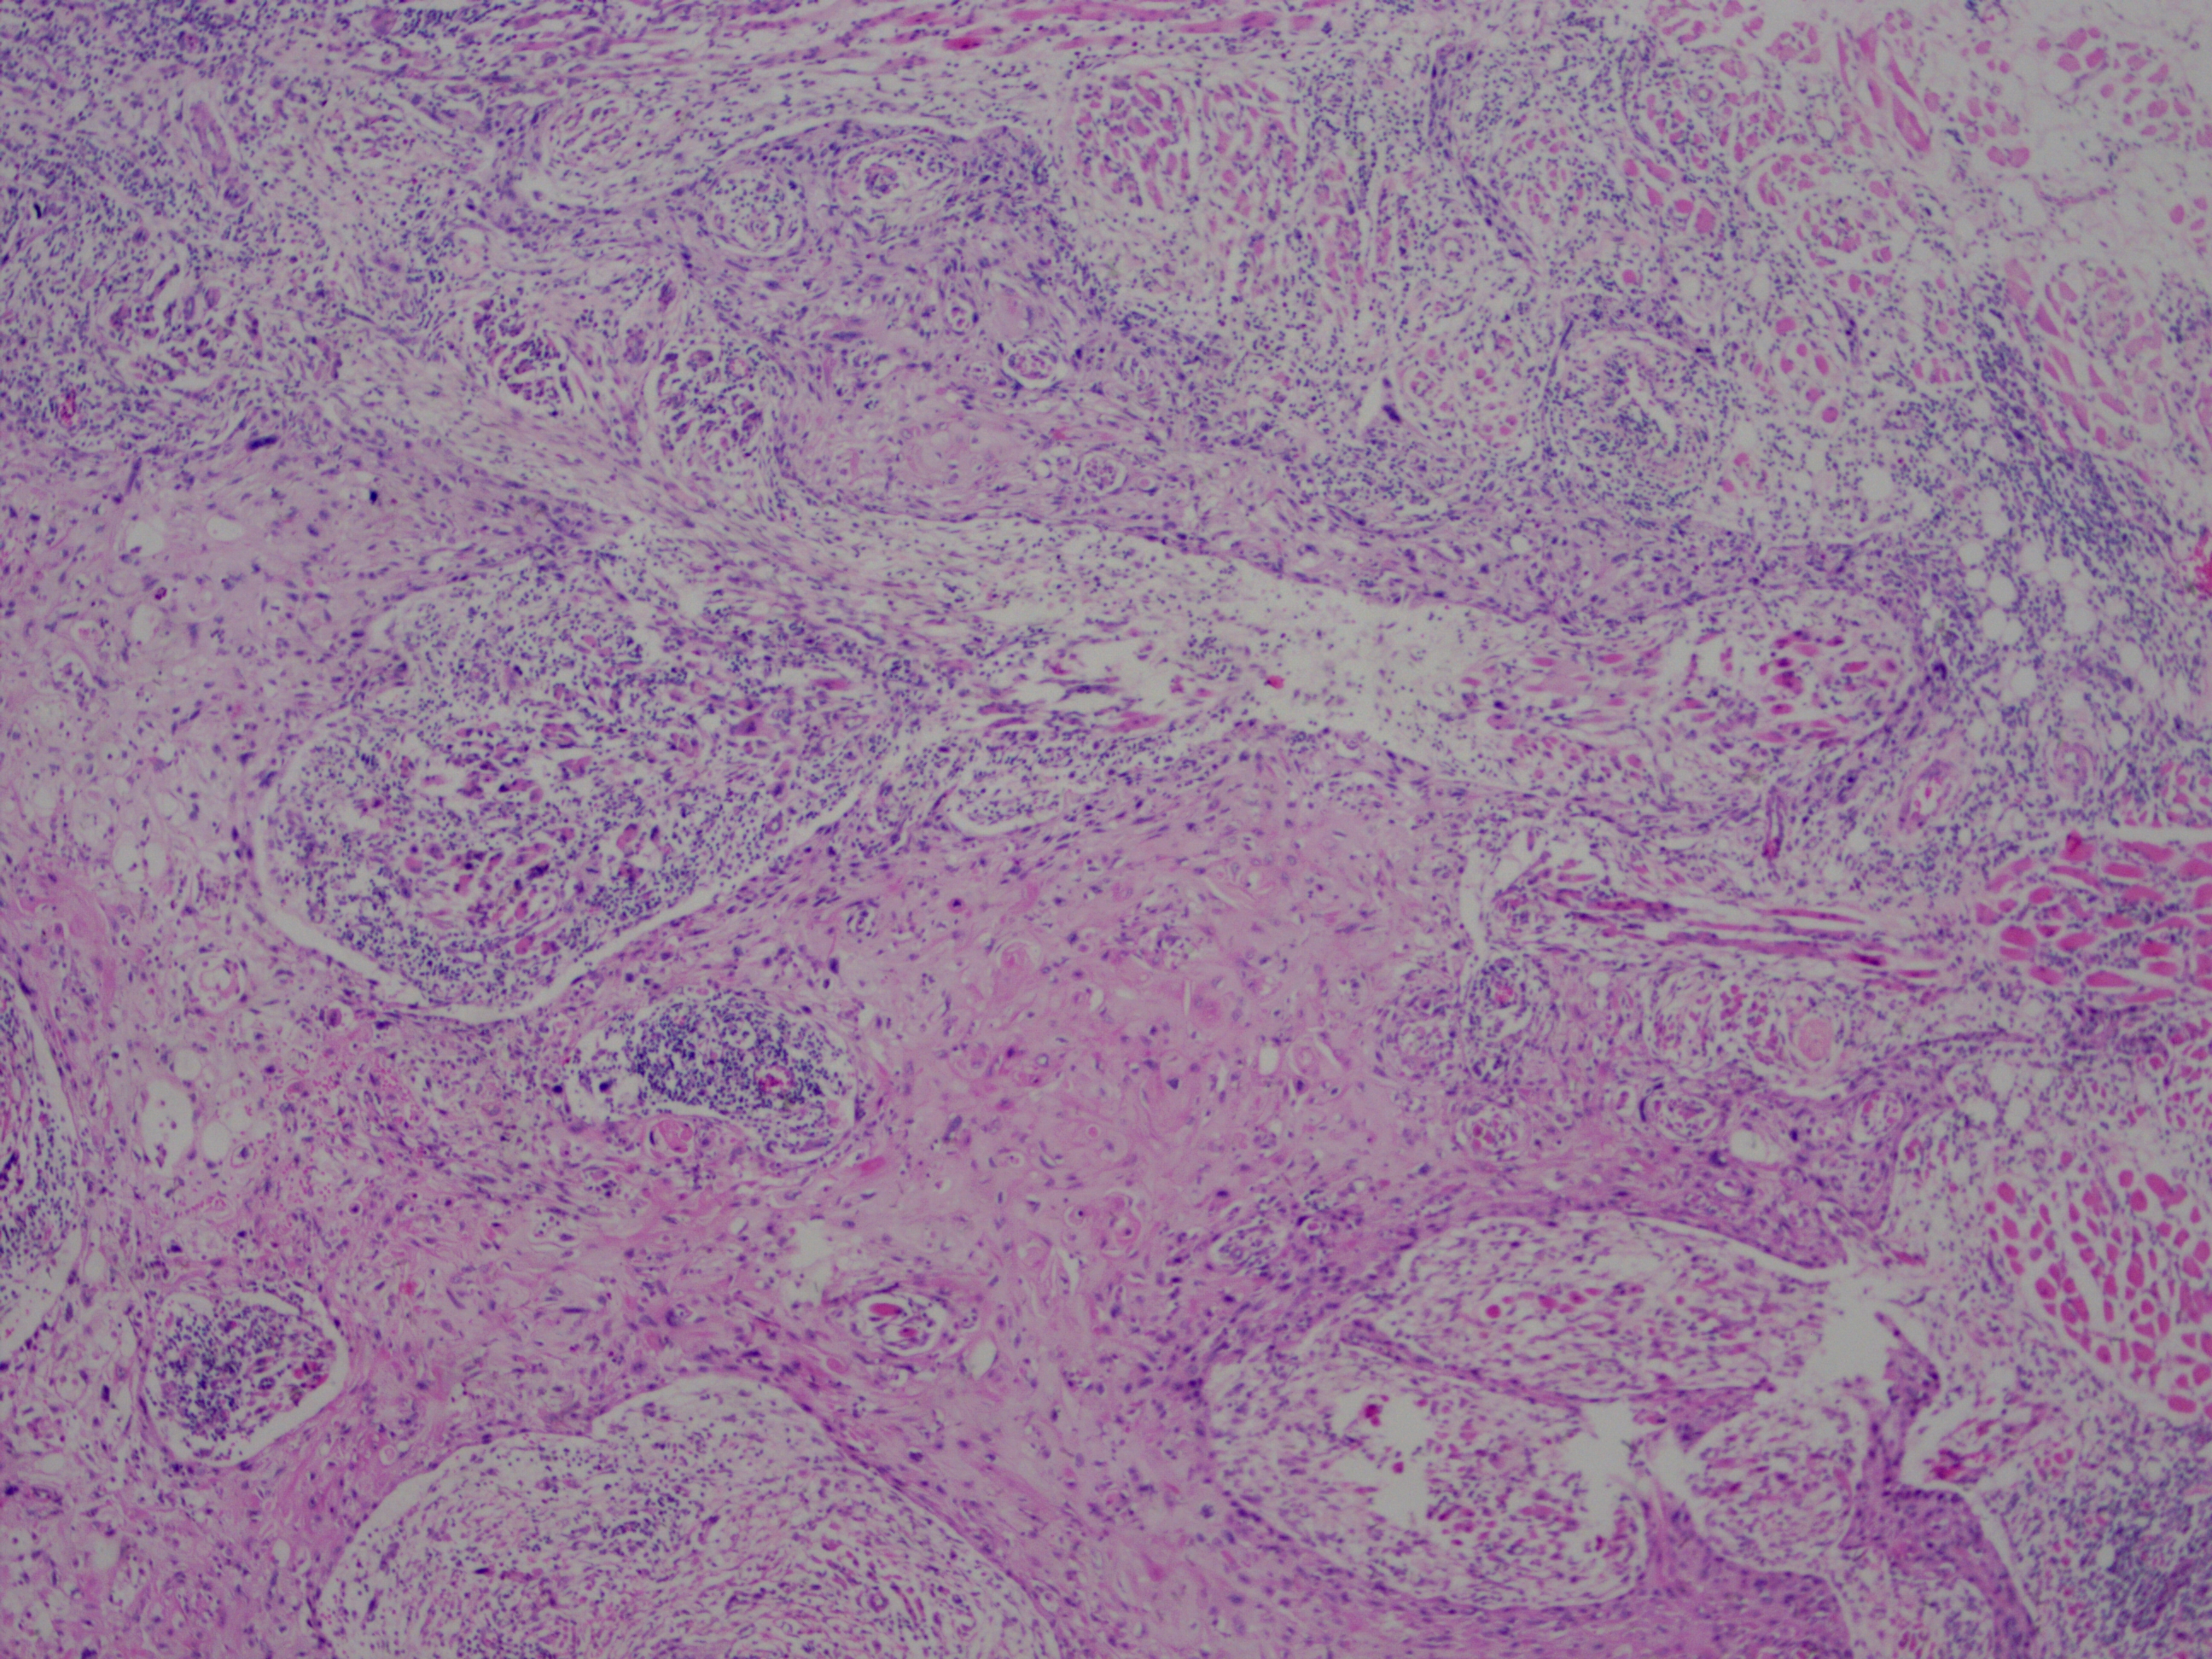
Figure 1. H&E, ×40.
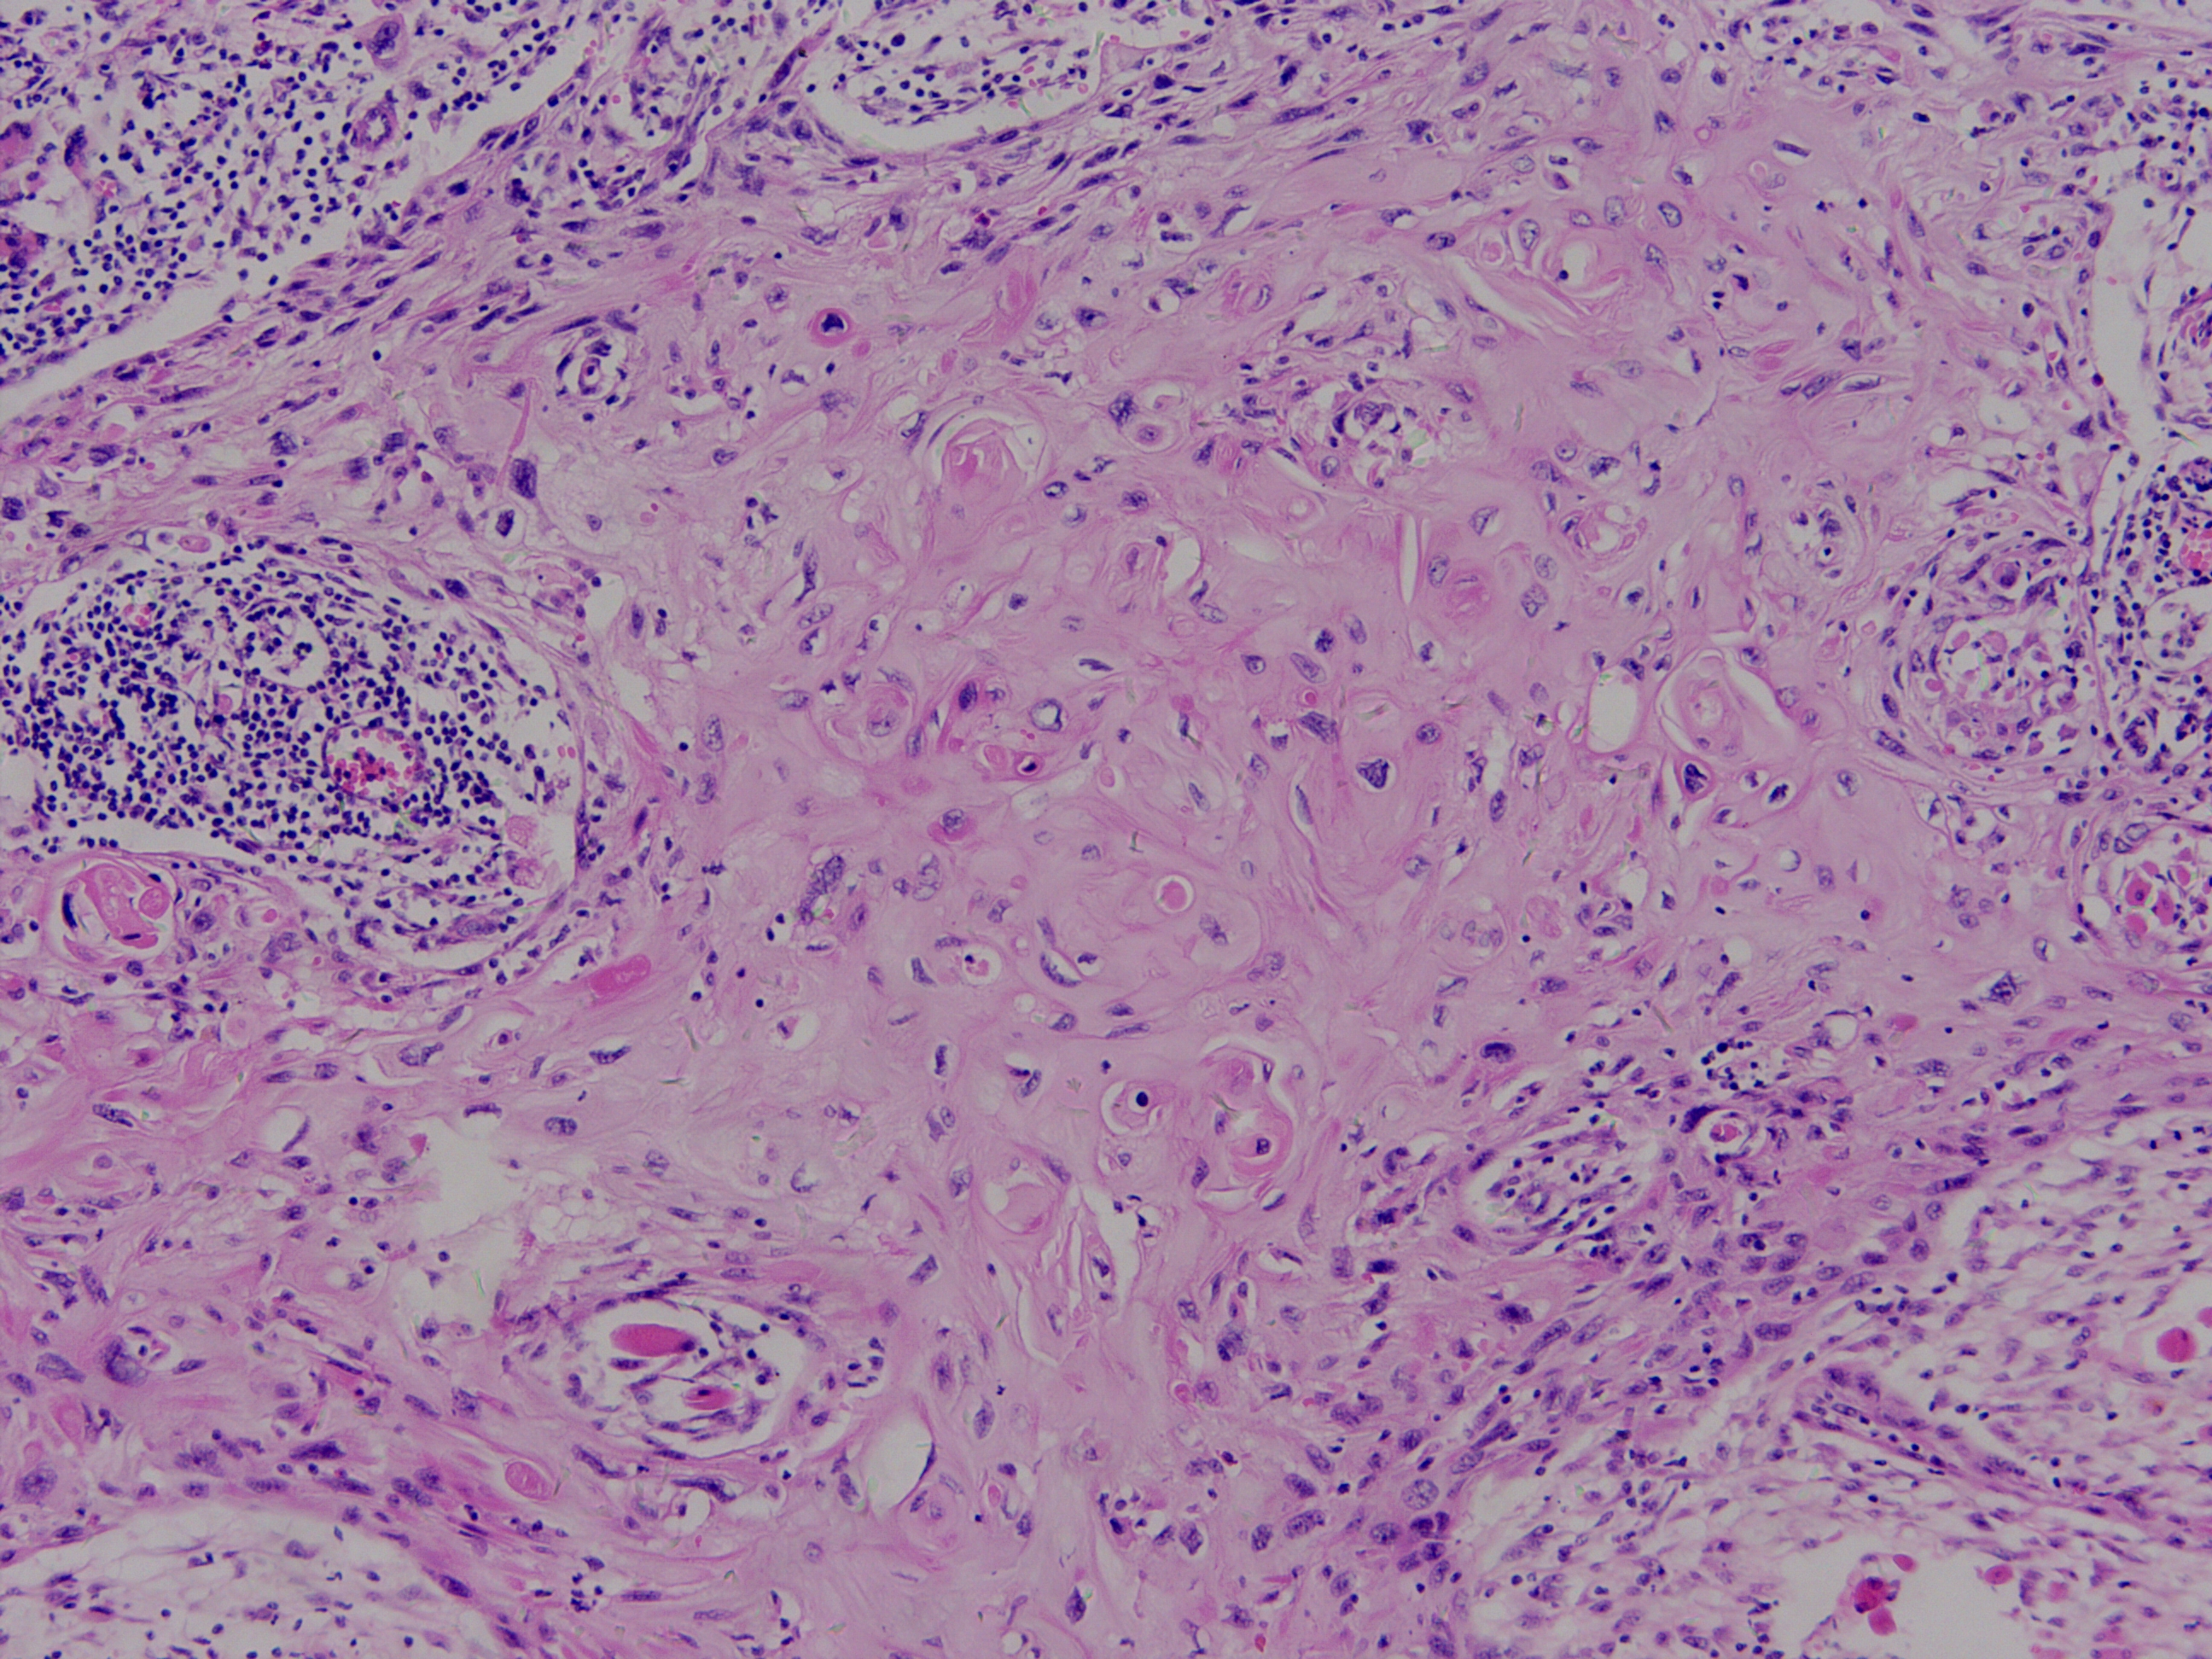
Figure 2. H&E, ×100.
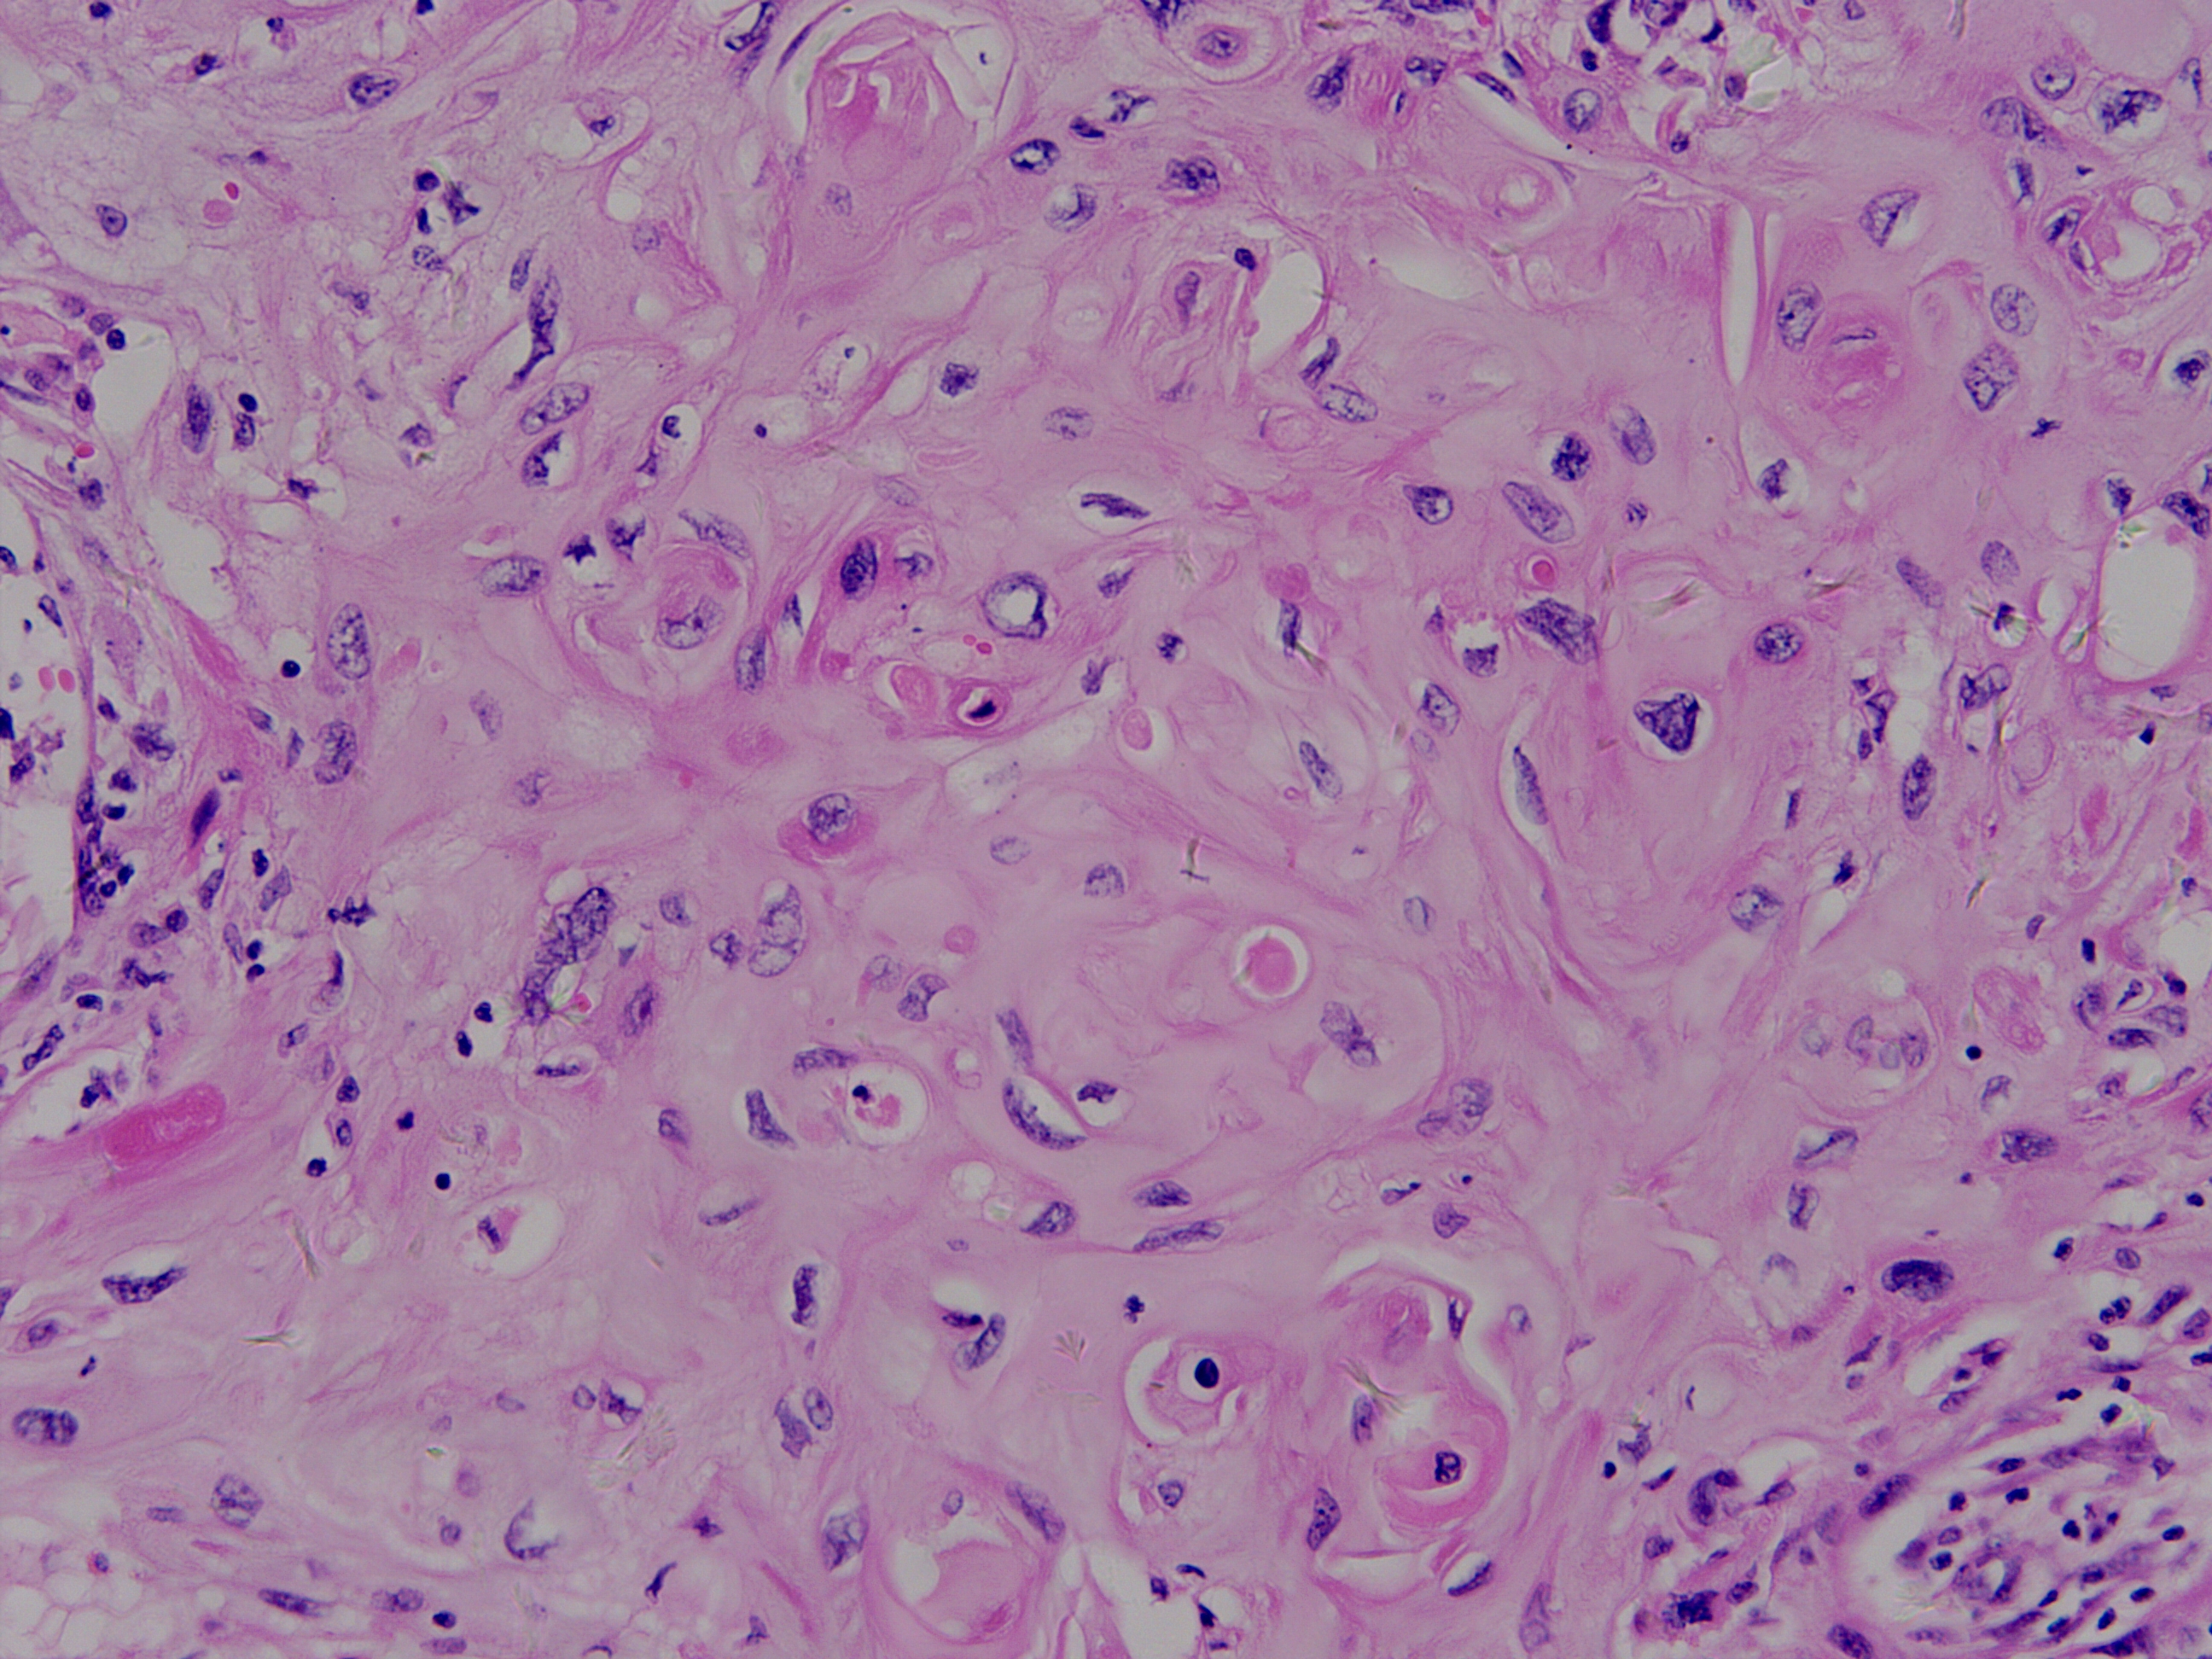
Figure 3. H&E, ×200.
Paraffin section from the tongue, H&E: three microscope photos from the tumor core.
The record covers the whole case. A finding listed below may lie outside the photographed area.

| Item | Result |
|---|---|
| Diagnosis | oral squamous cell carcinoma |
| Tumor differentiation | well differentiated |
| Vascular invasion | not noted |
| Perineural invasion | not noted |
| Lymph node metastasis | not noted |
| Surgical margin | clear of tumor |